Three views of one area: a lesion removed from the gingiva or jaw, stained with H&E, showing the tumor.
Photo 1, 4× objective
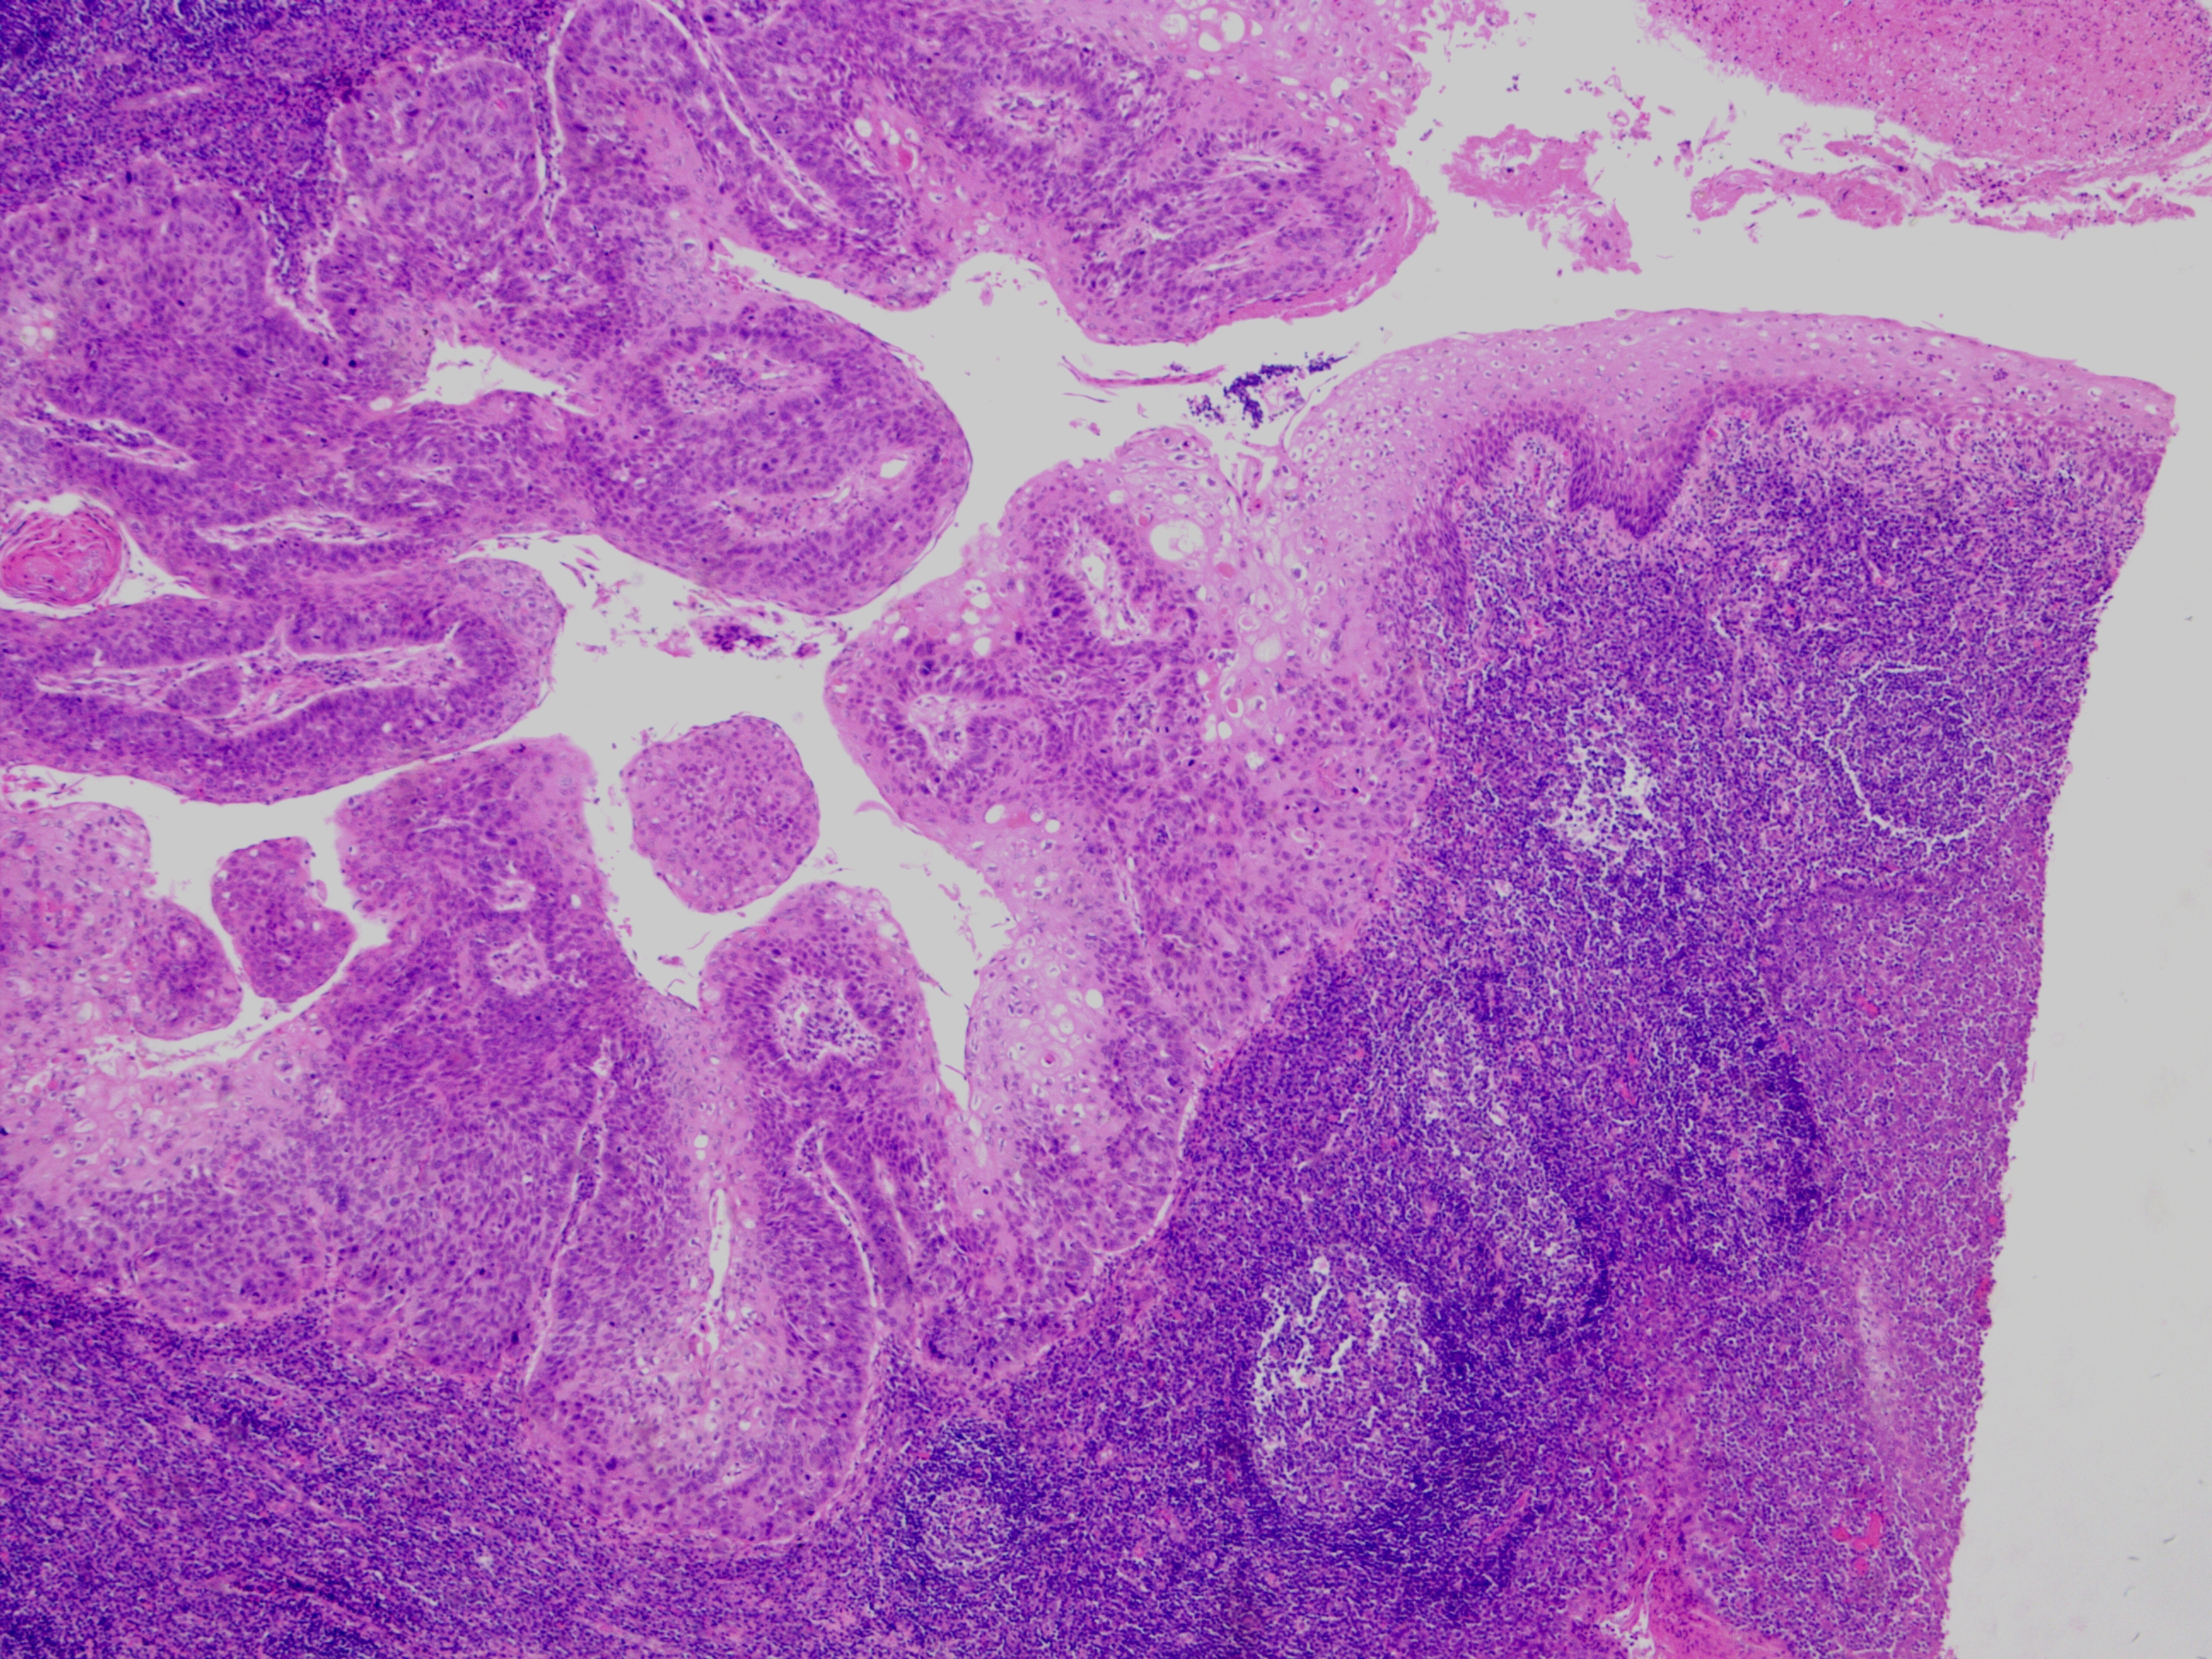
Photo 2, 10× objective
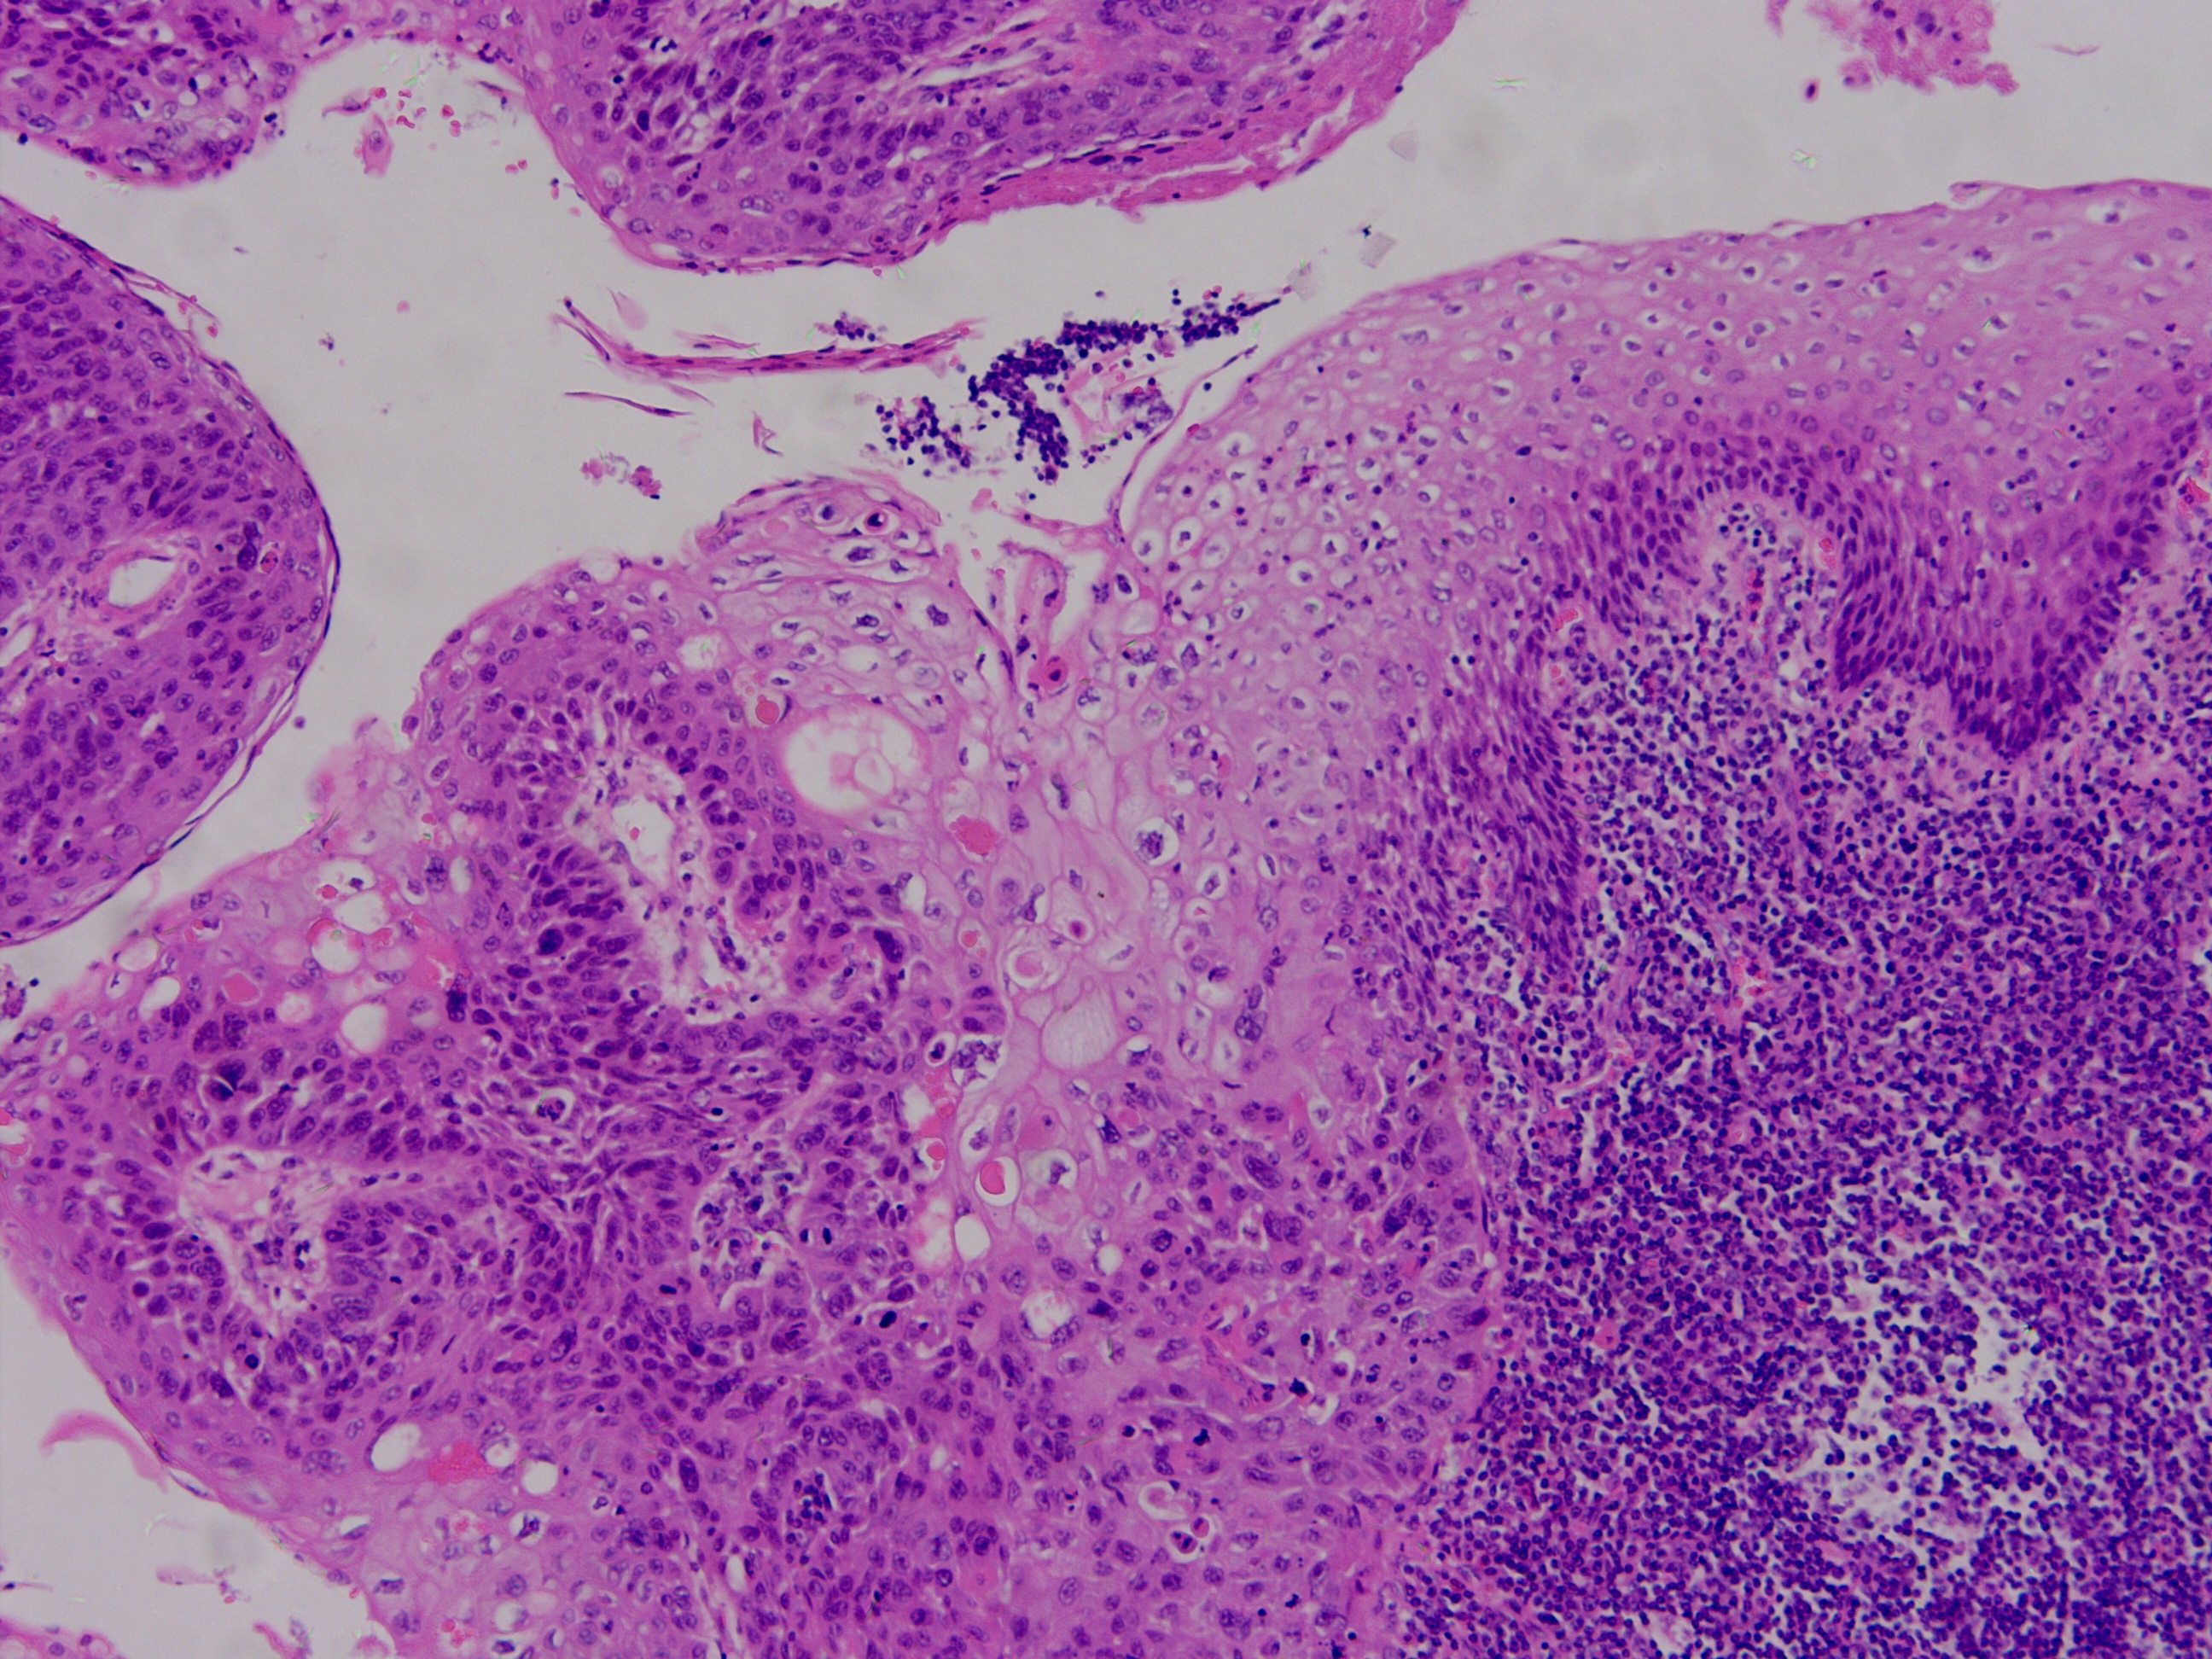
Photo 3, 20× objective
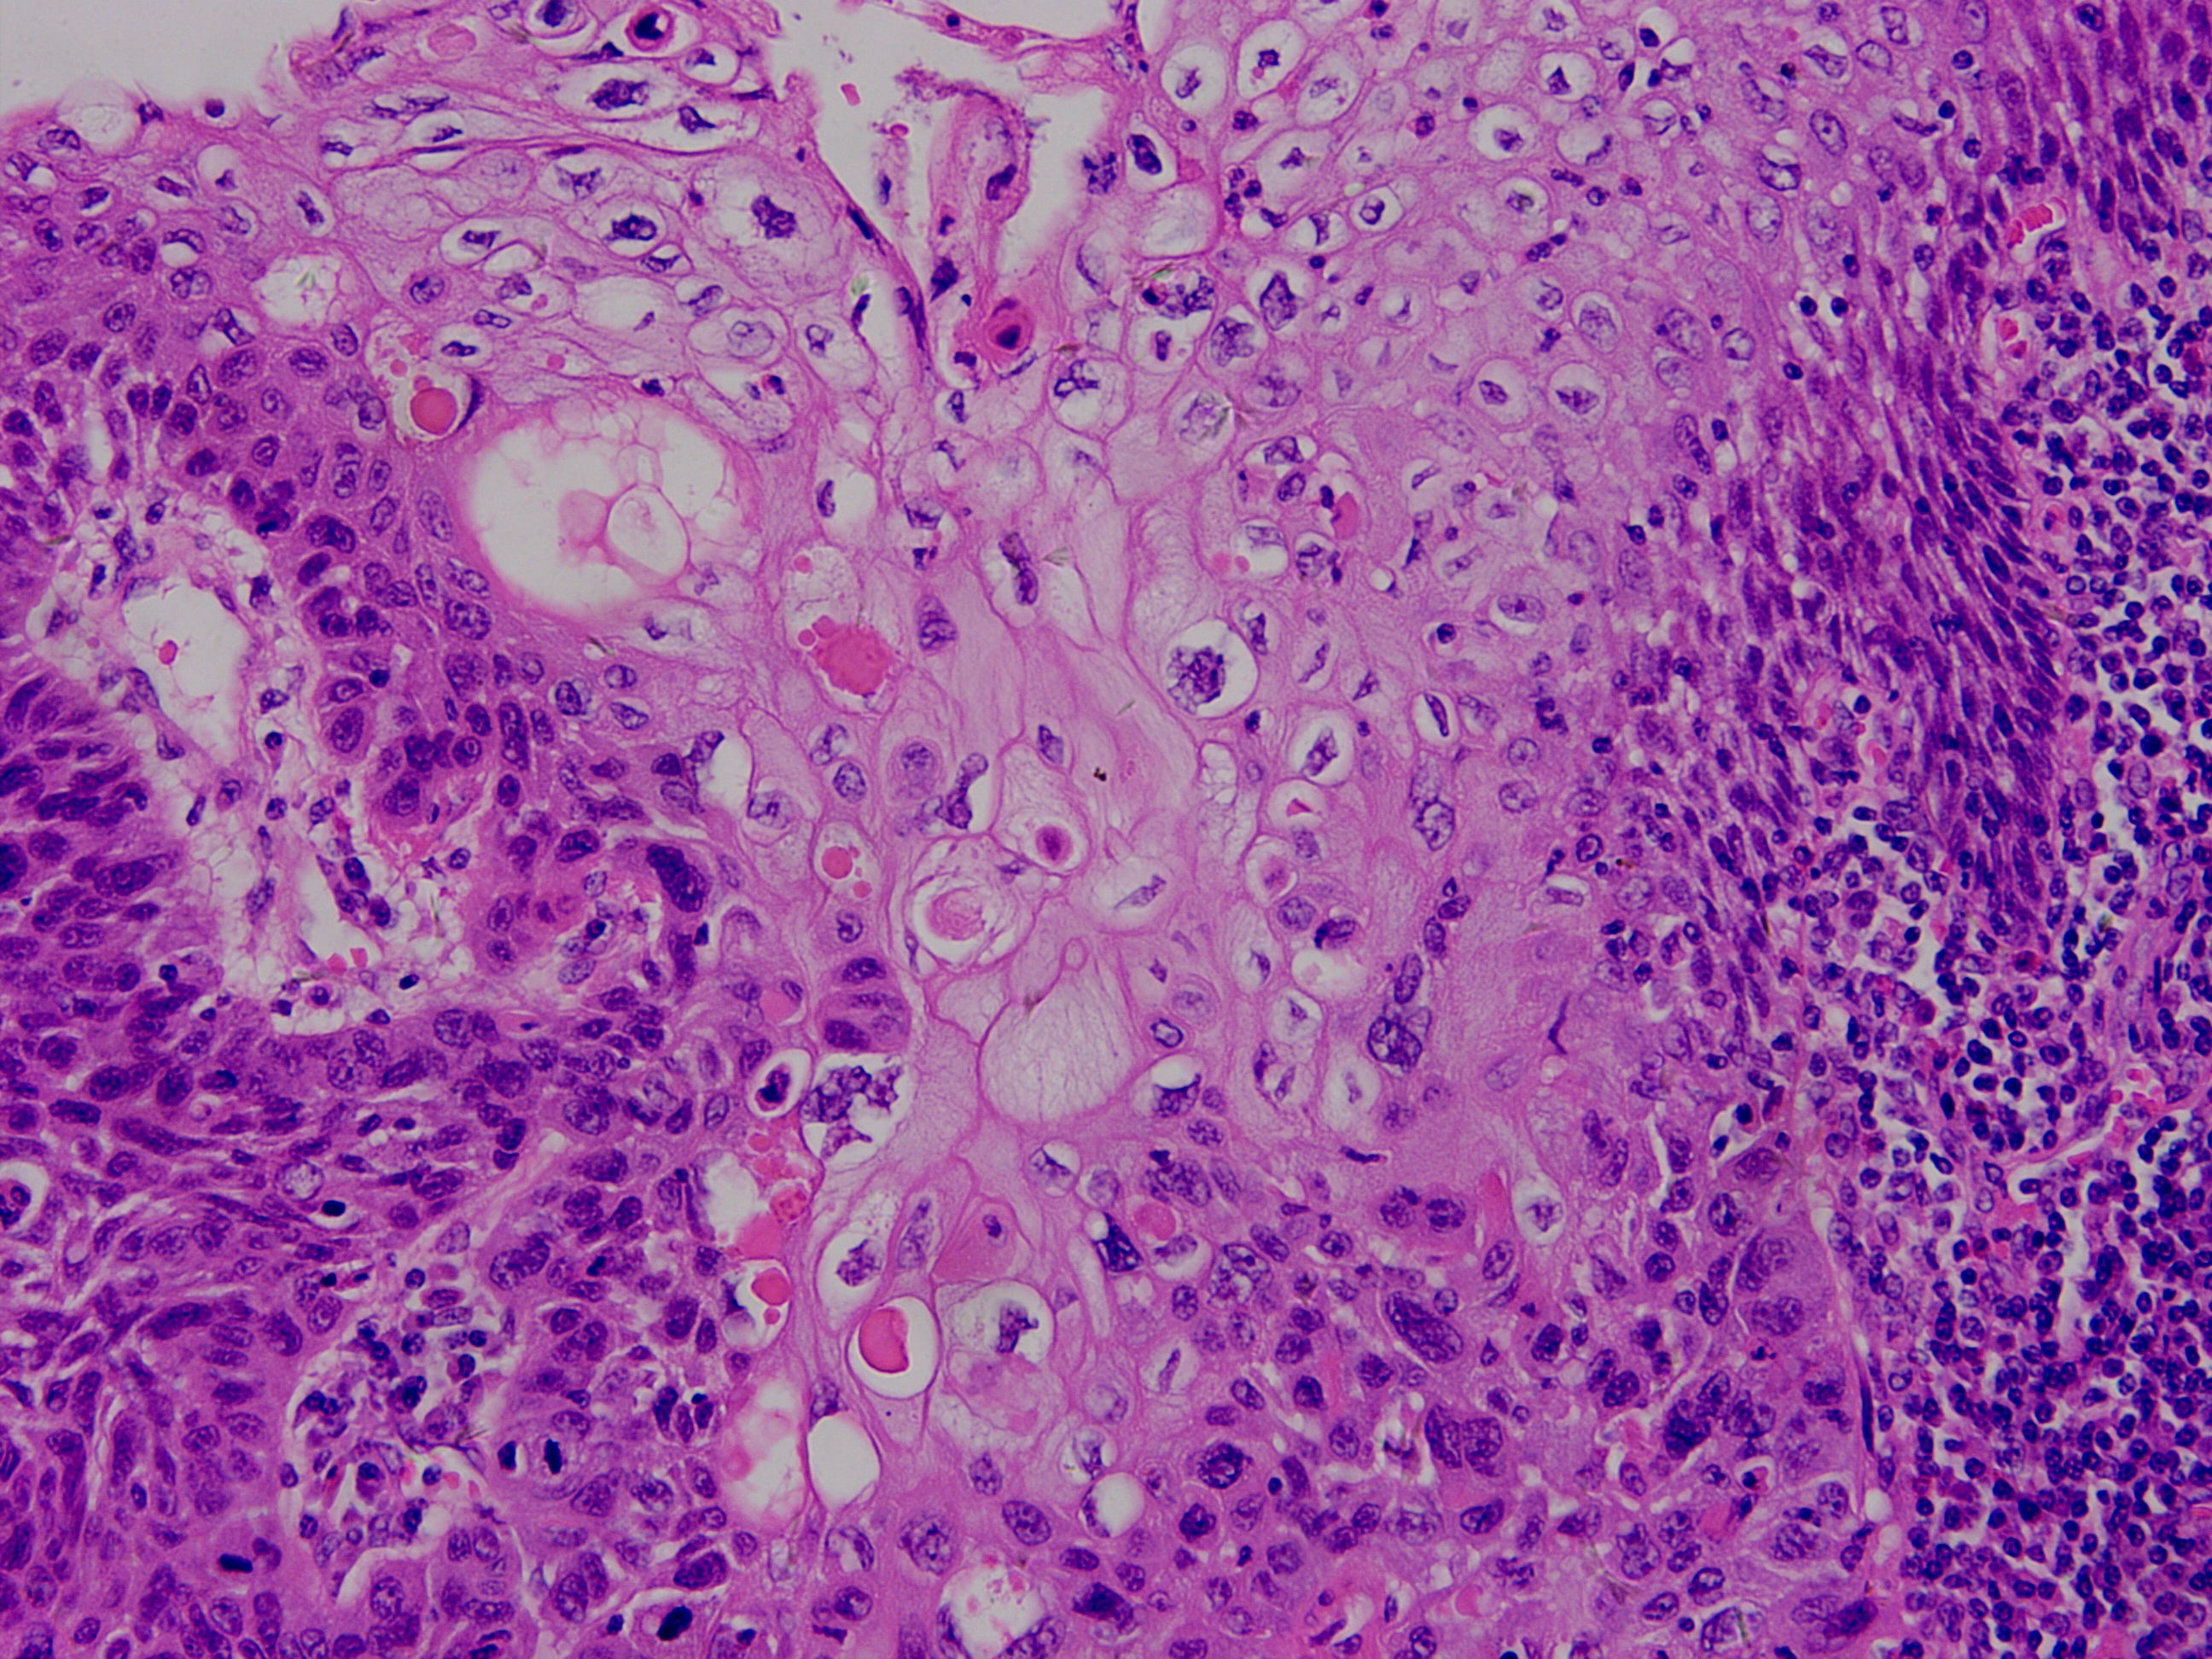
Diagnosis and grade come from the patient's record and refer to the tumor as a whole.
The tumor was diagnosed as moderately differentiated squamous cell carcinoma (G2).